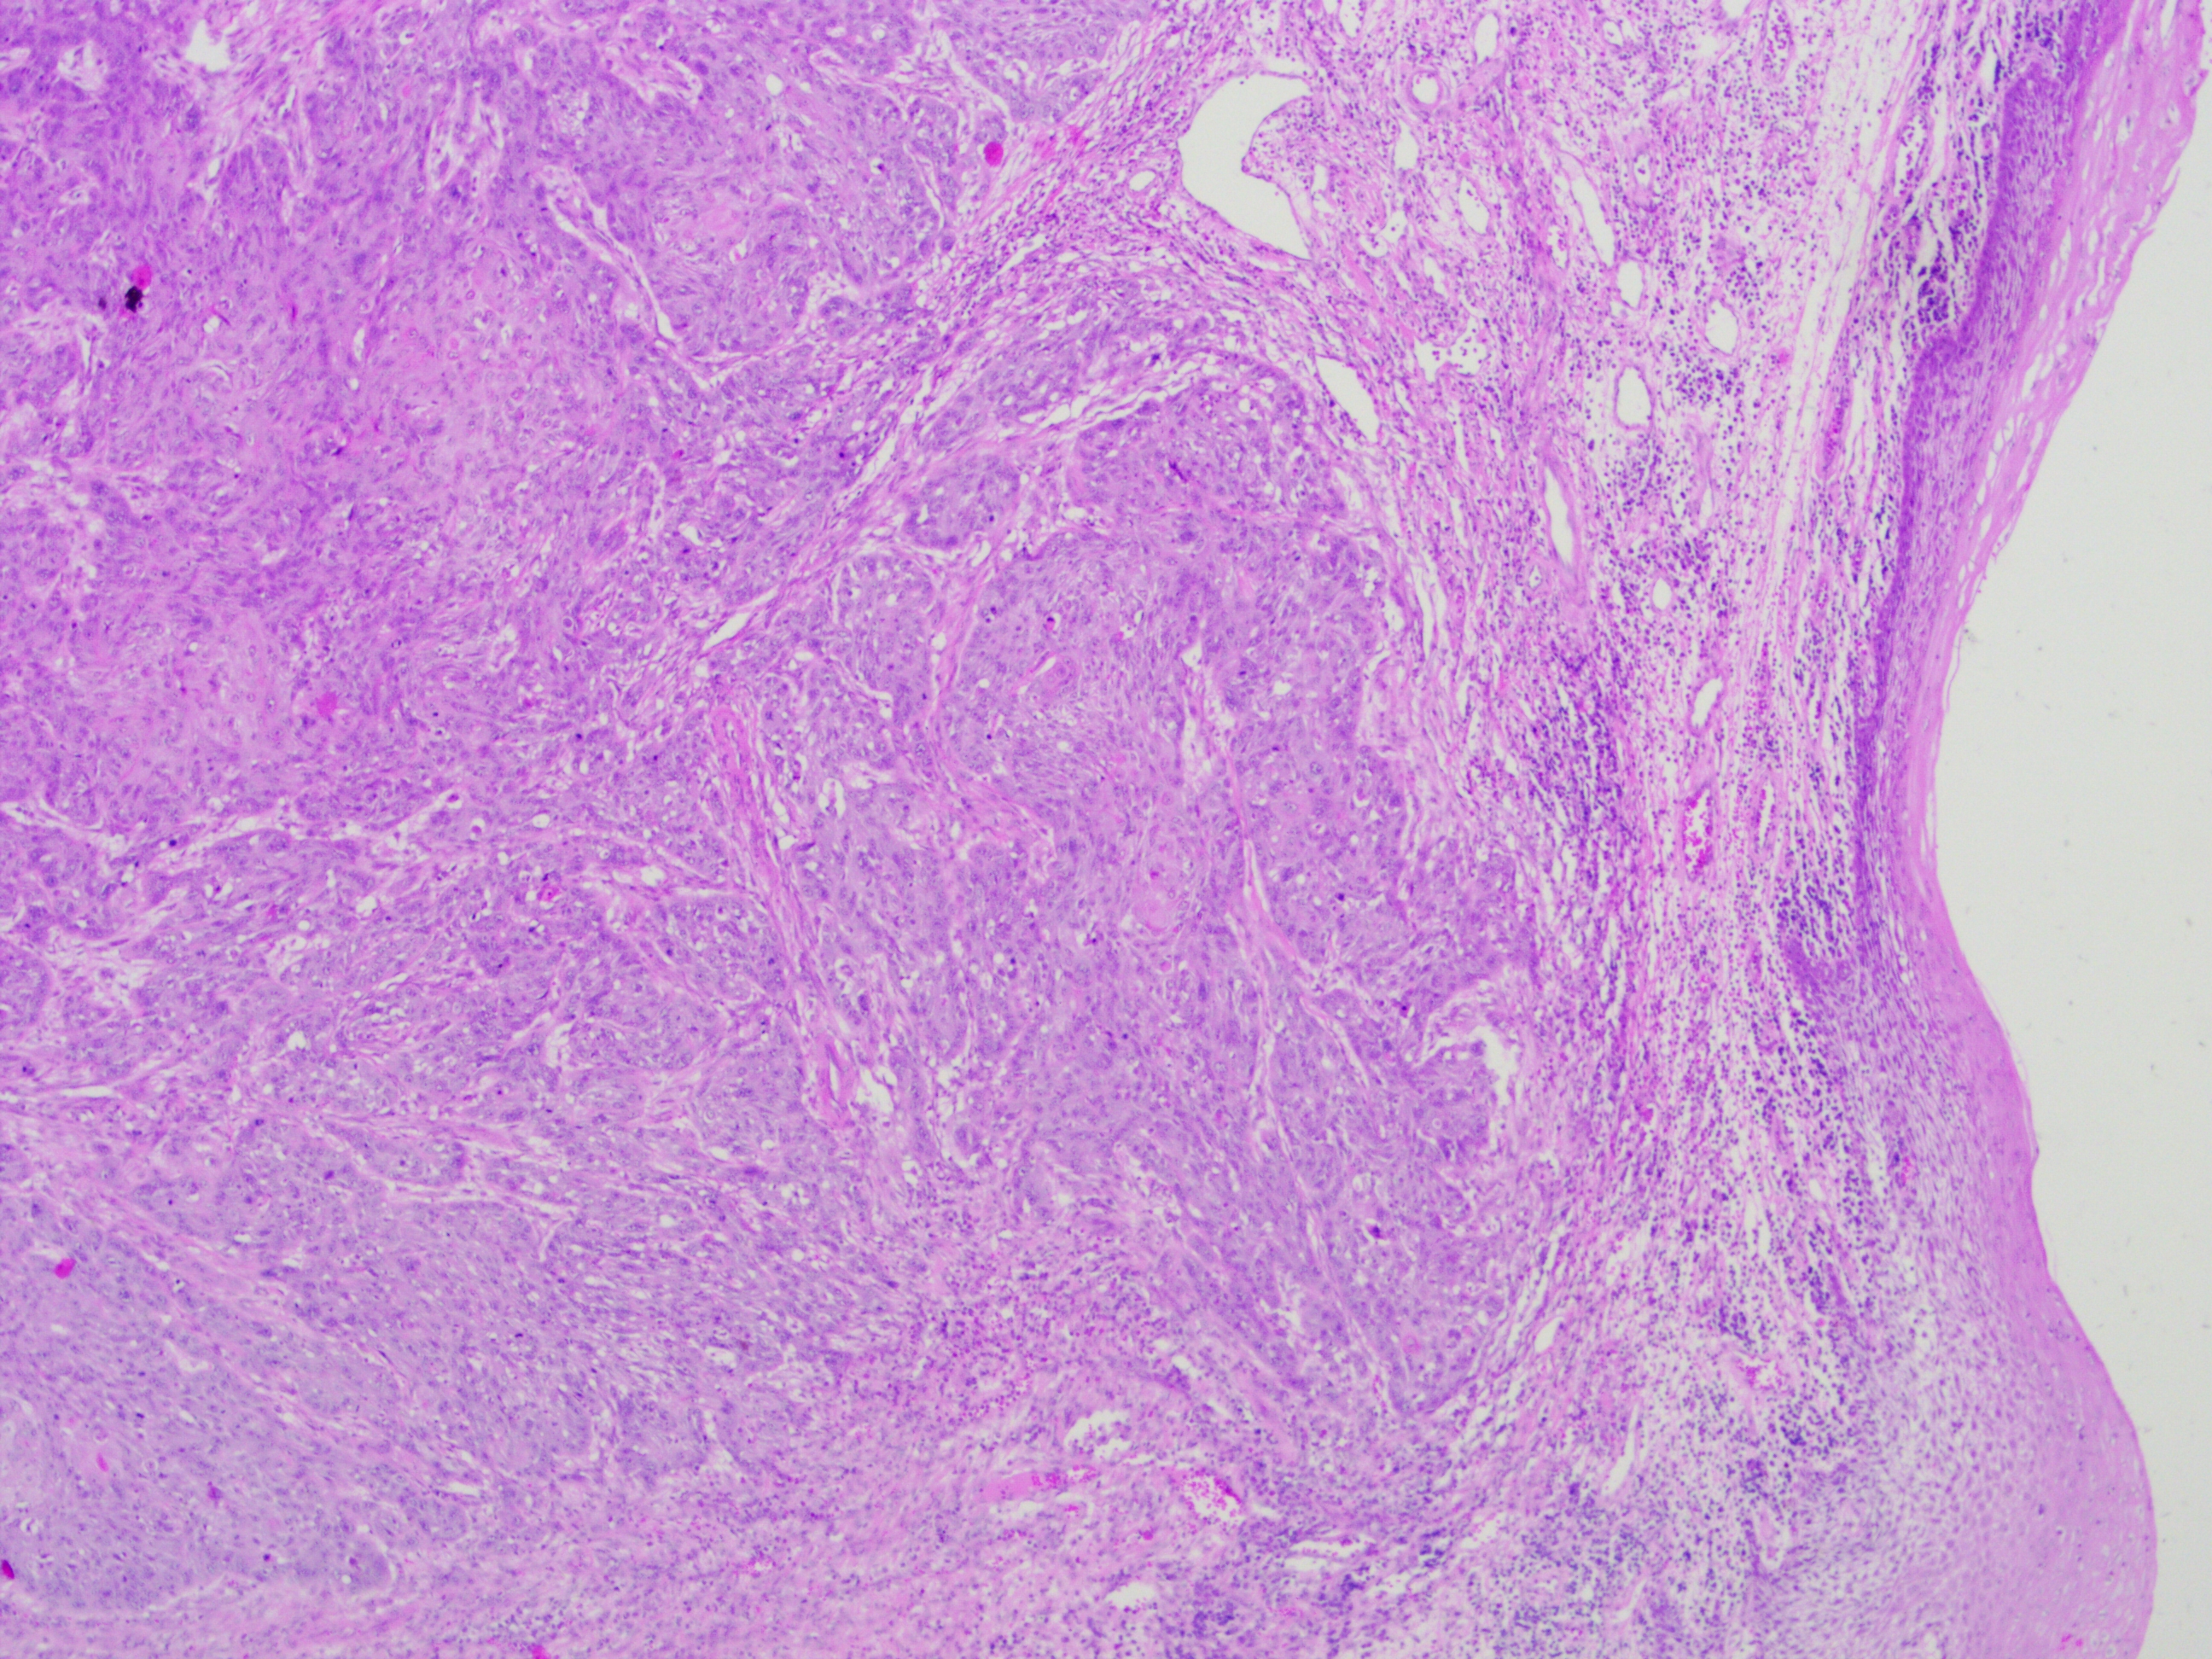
Image 1: H&E stain, 4x objective.
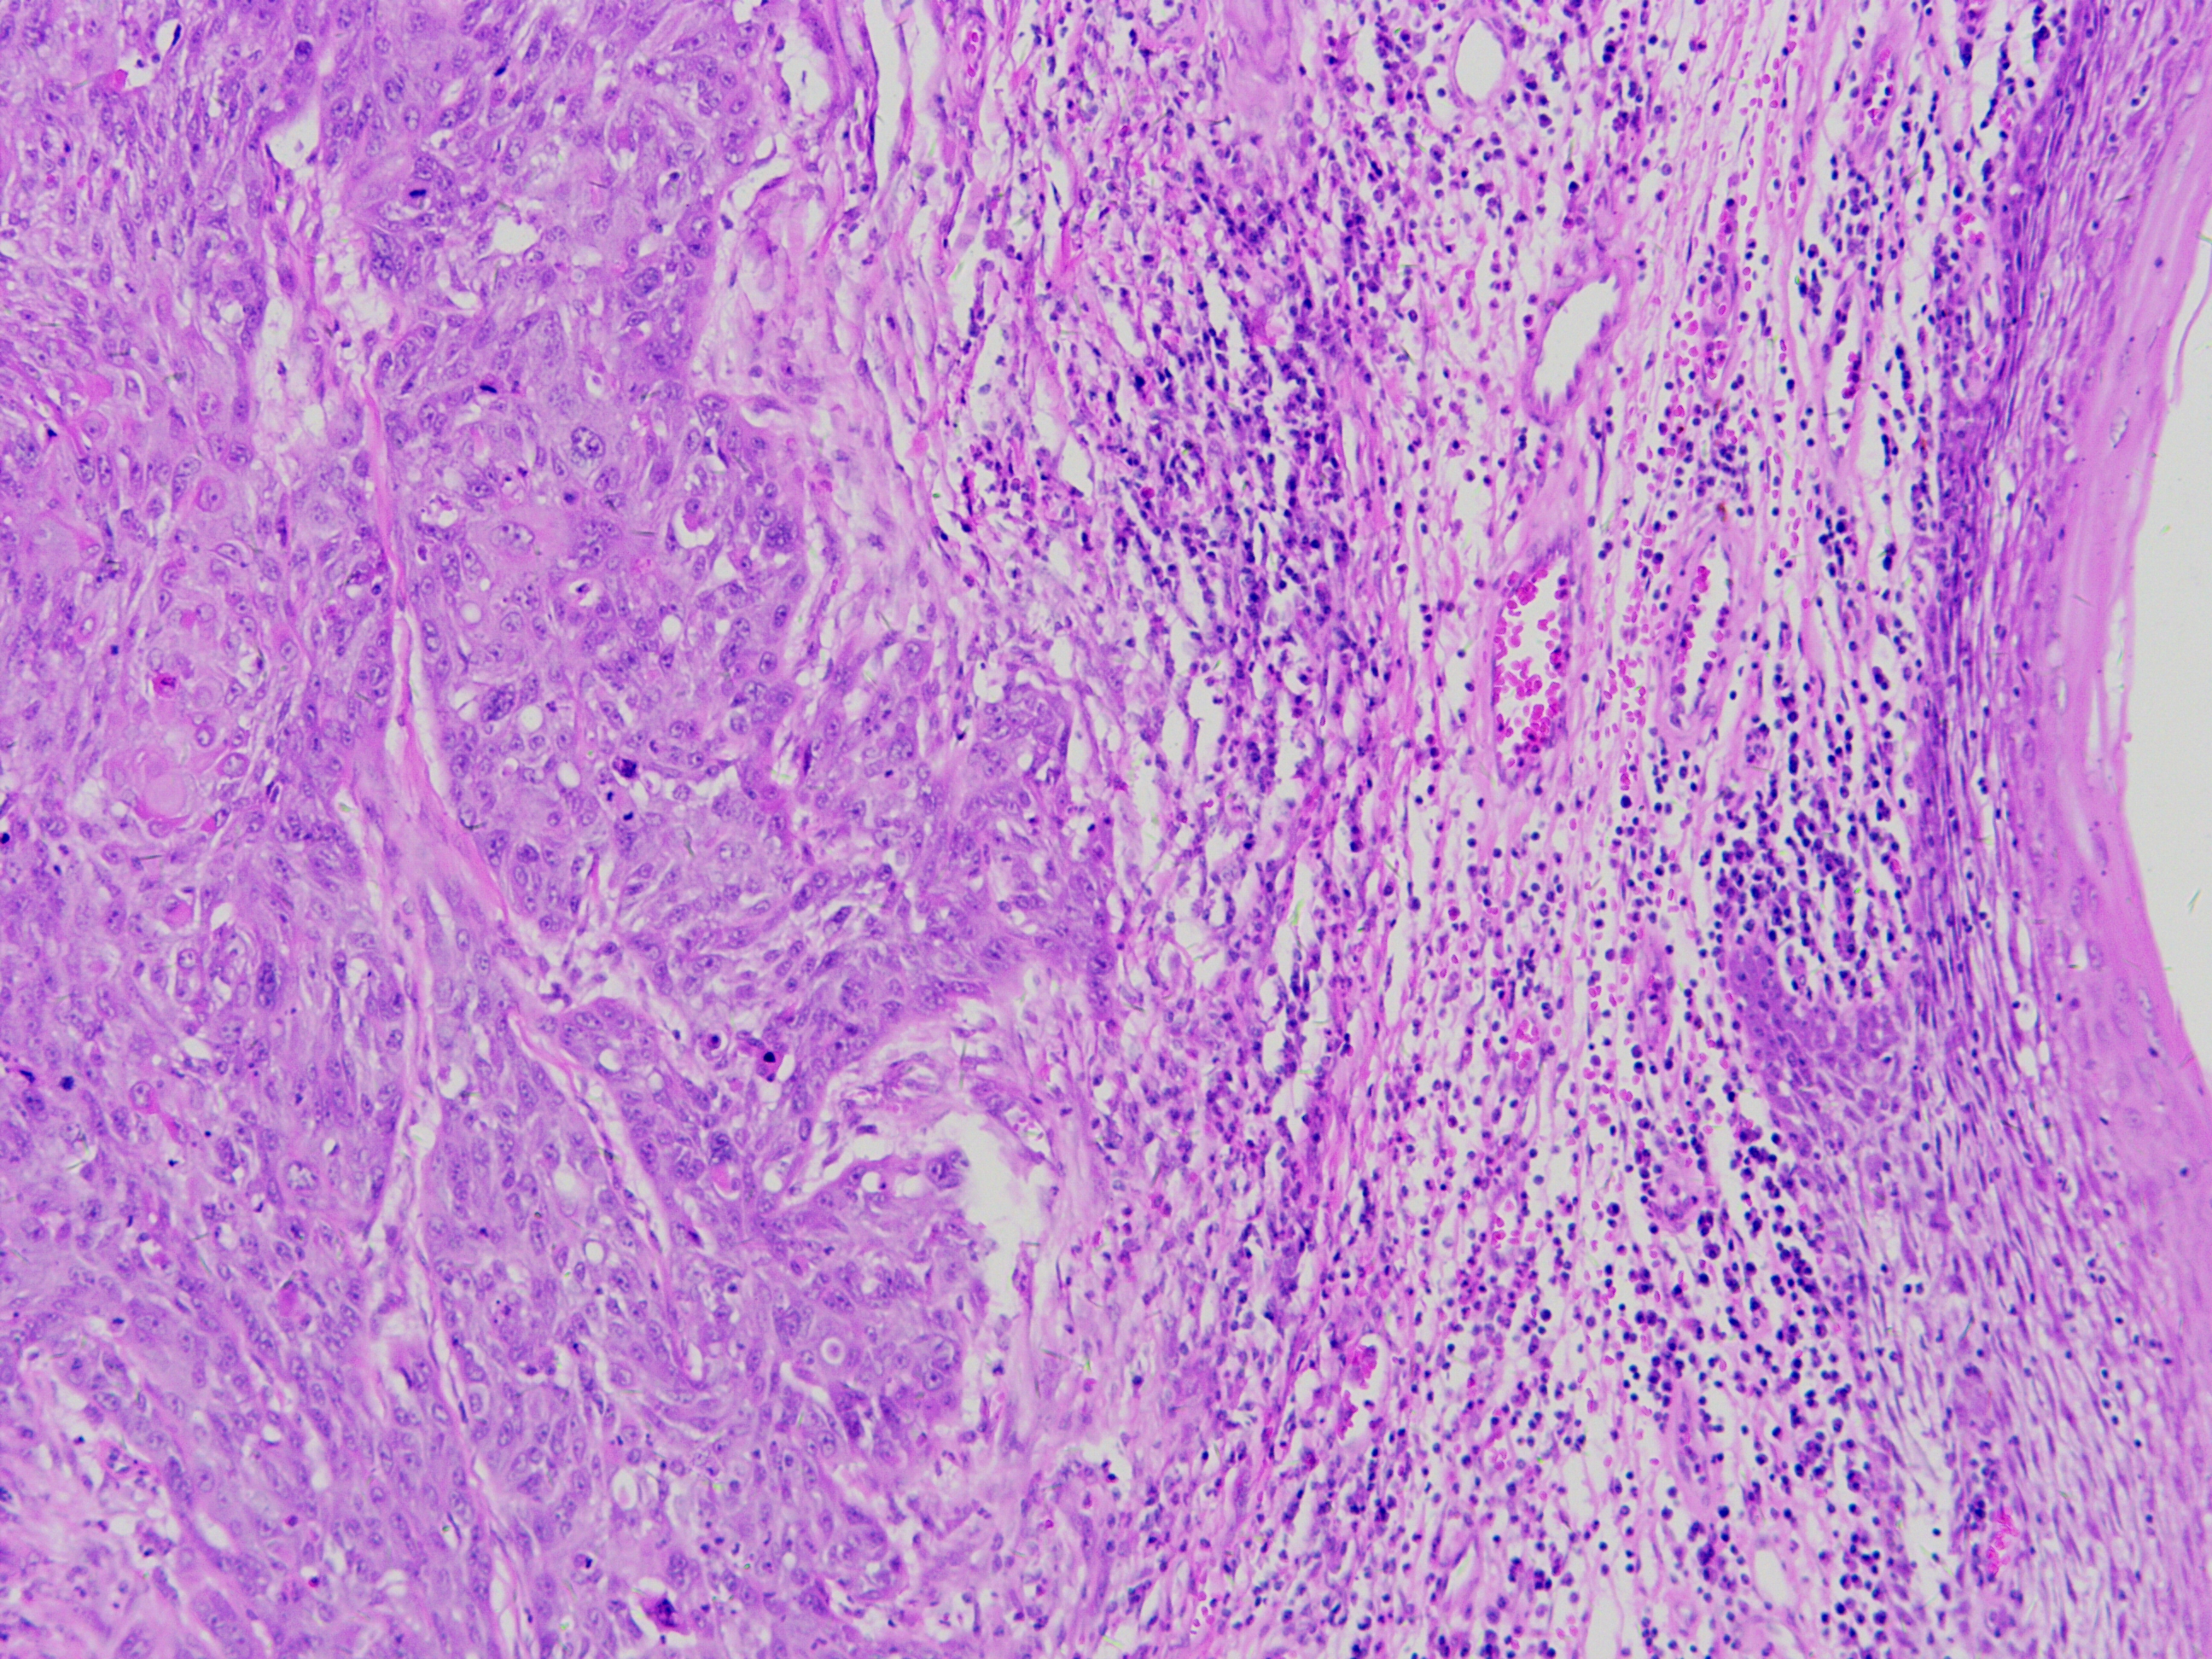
Image 2: H&E stain, 10x objective.
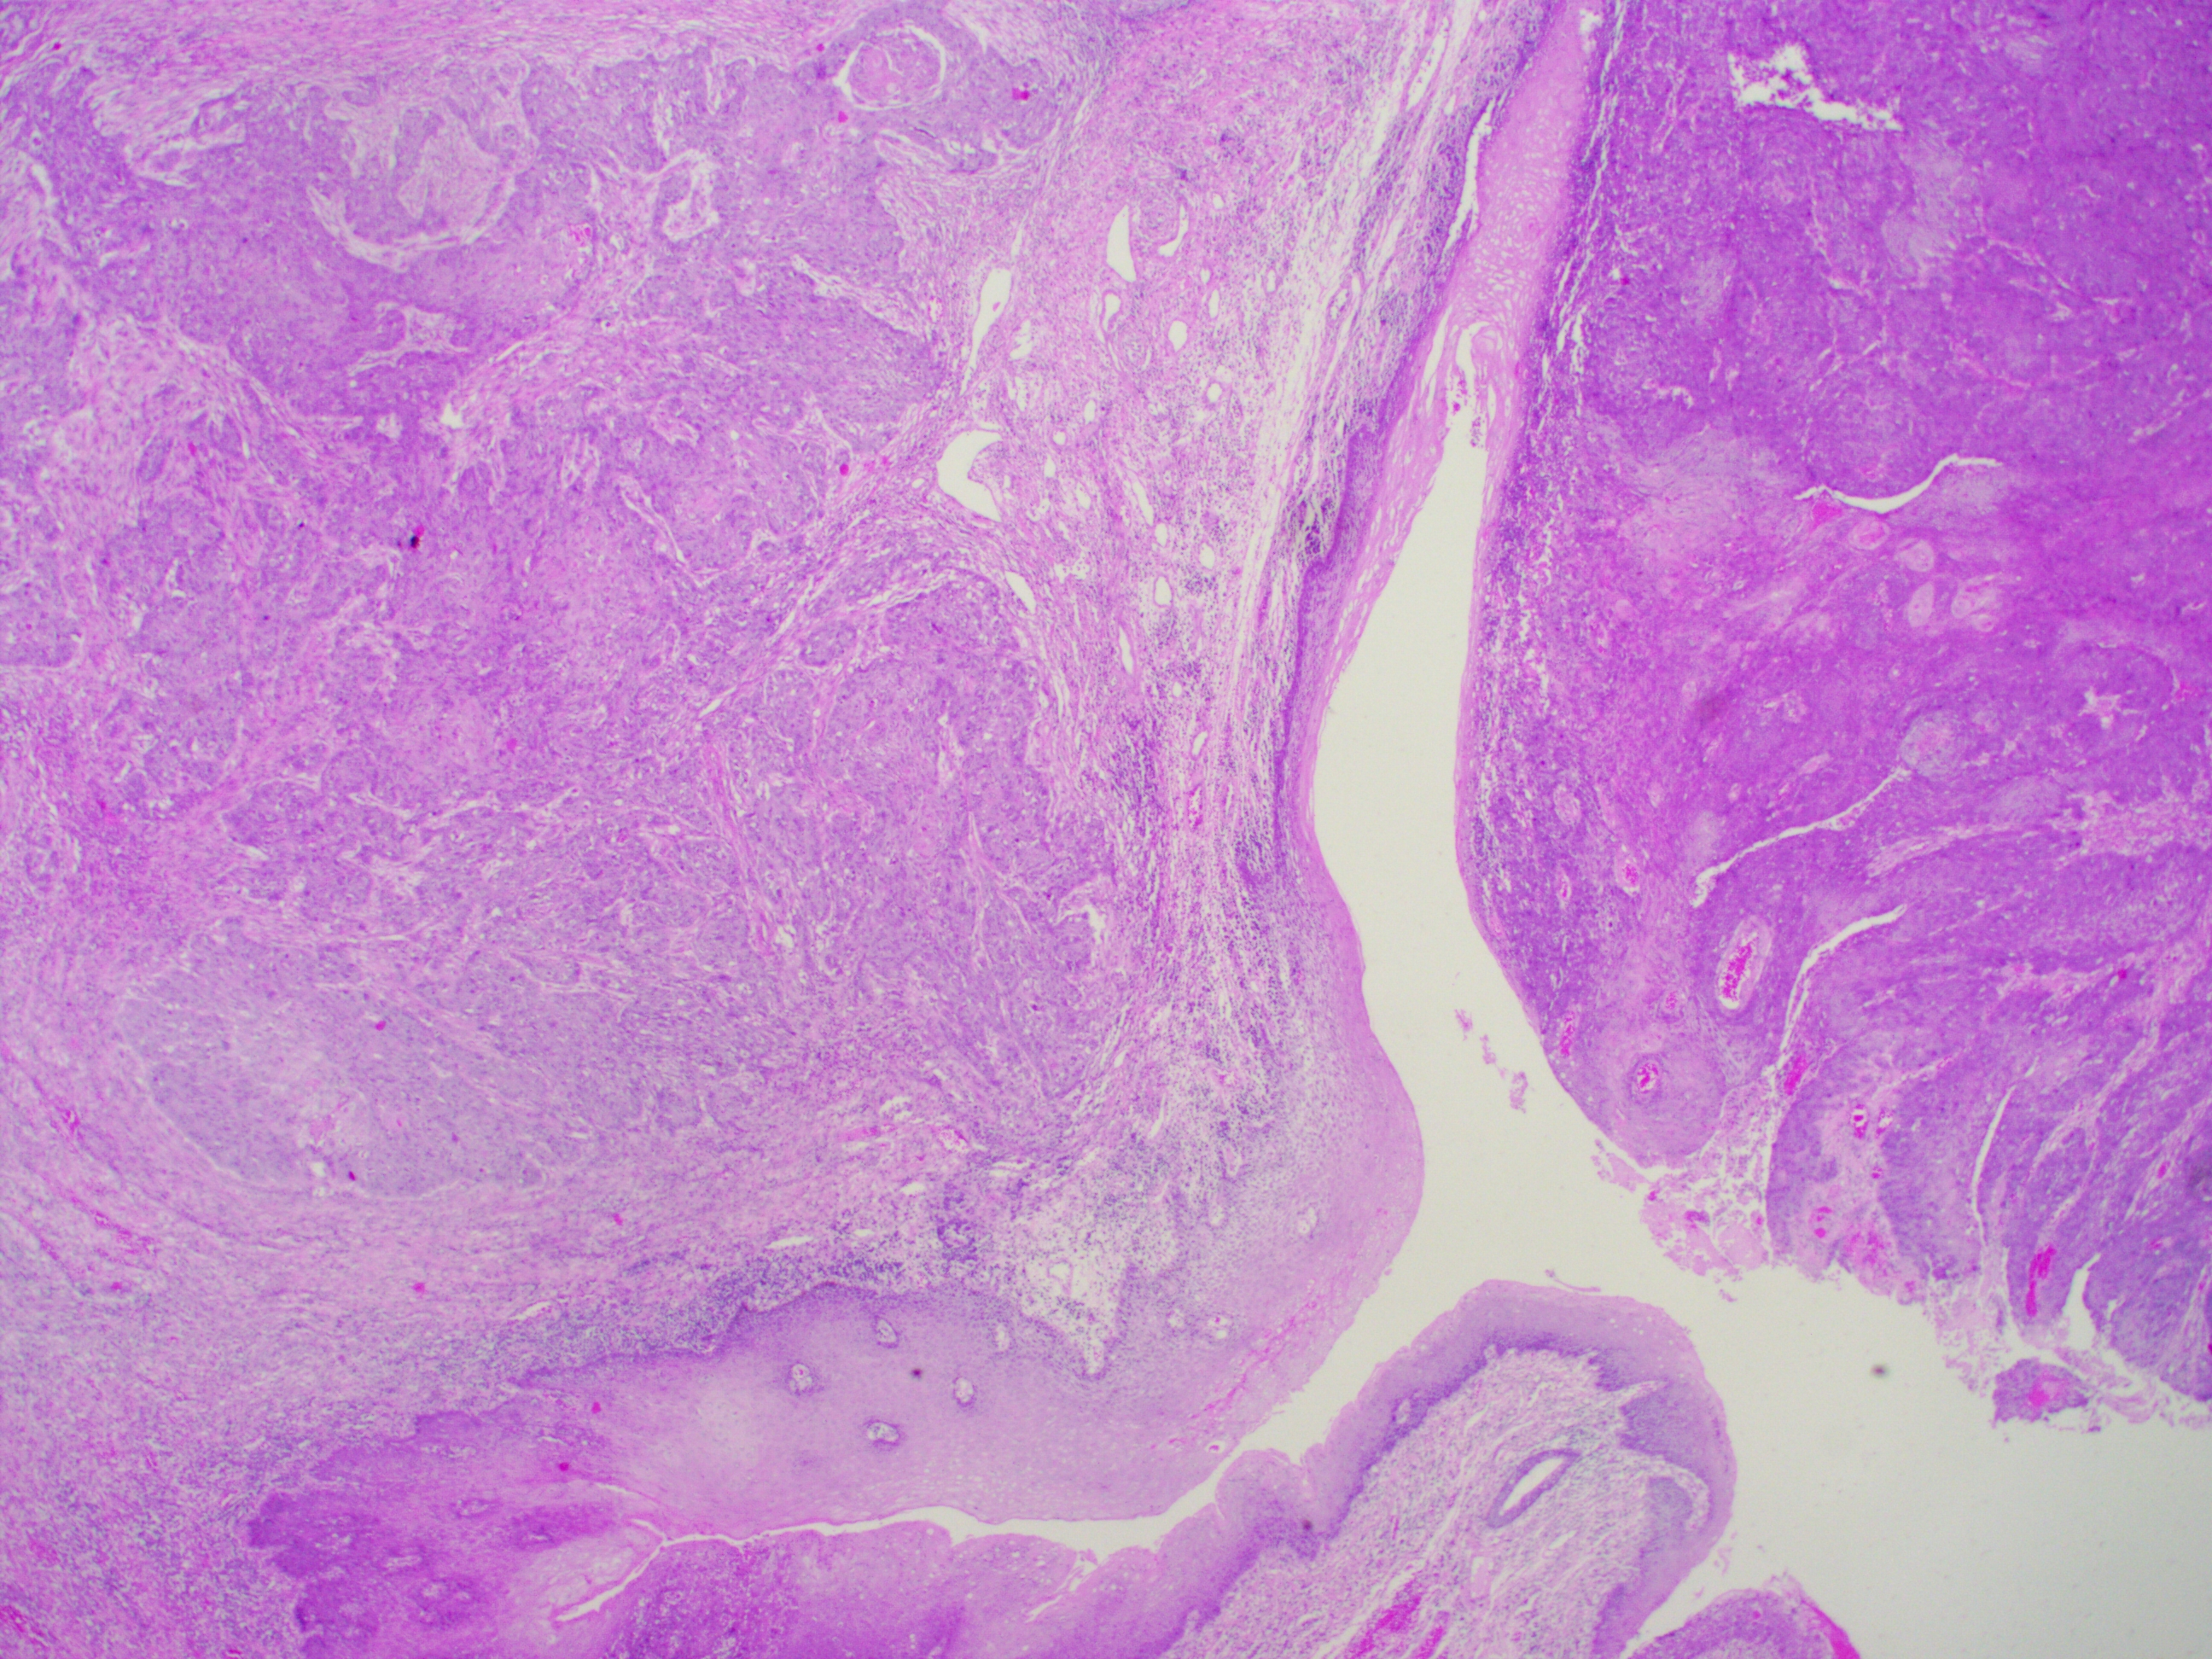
Image 3: H&E stain, 2x objective.
Paraffin section from the tongue, H&E: three microscope photos from the tumor.
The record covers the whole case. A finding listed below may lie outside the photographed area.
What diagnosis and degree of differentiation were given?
Squamous cell carcinoma (SCC), moderately differentiated.
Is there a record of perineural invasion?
No, none was recorded.
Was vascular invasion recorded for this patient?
No, none was recorded.
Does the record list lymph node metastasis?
Yes, this was recorded.
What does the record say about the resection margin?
Clear of tumor.